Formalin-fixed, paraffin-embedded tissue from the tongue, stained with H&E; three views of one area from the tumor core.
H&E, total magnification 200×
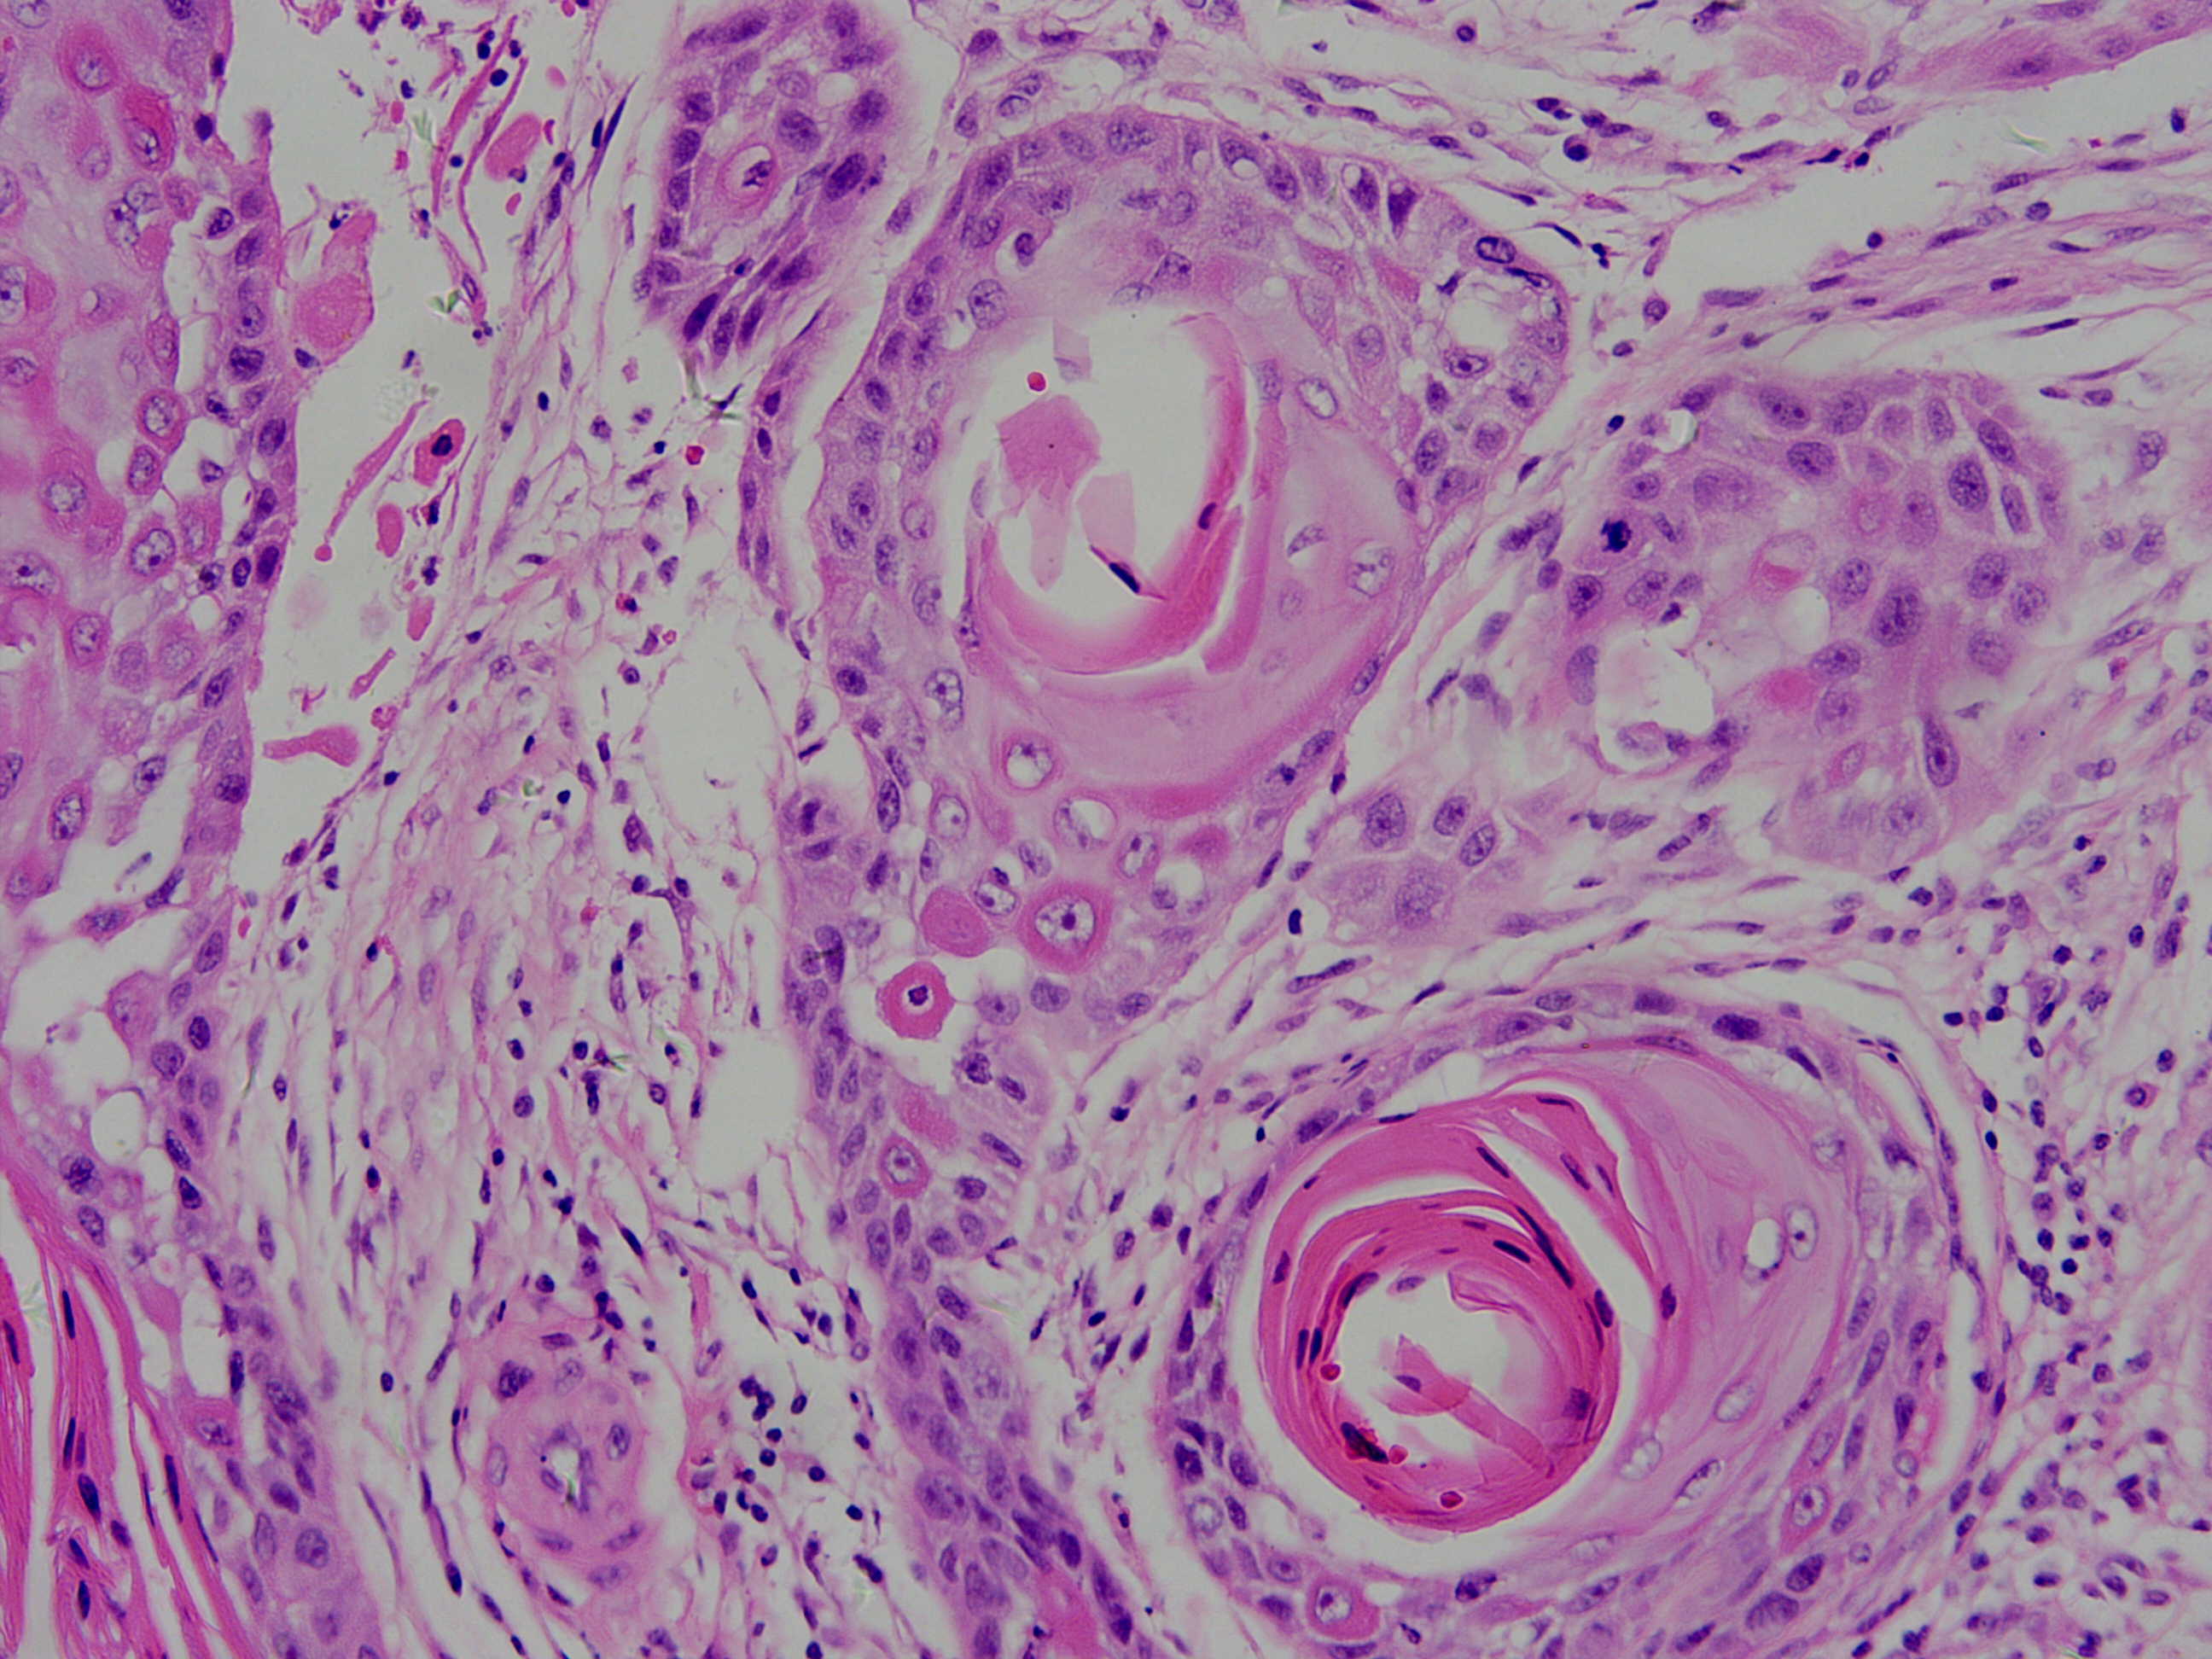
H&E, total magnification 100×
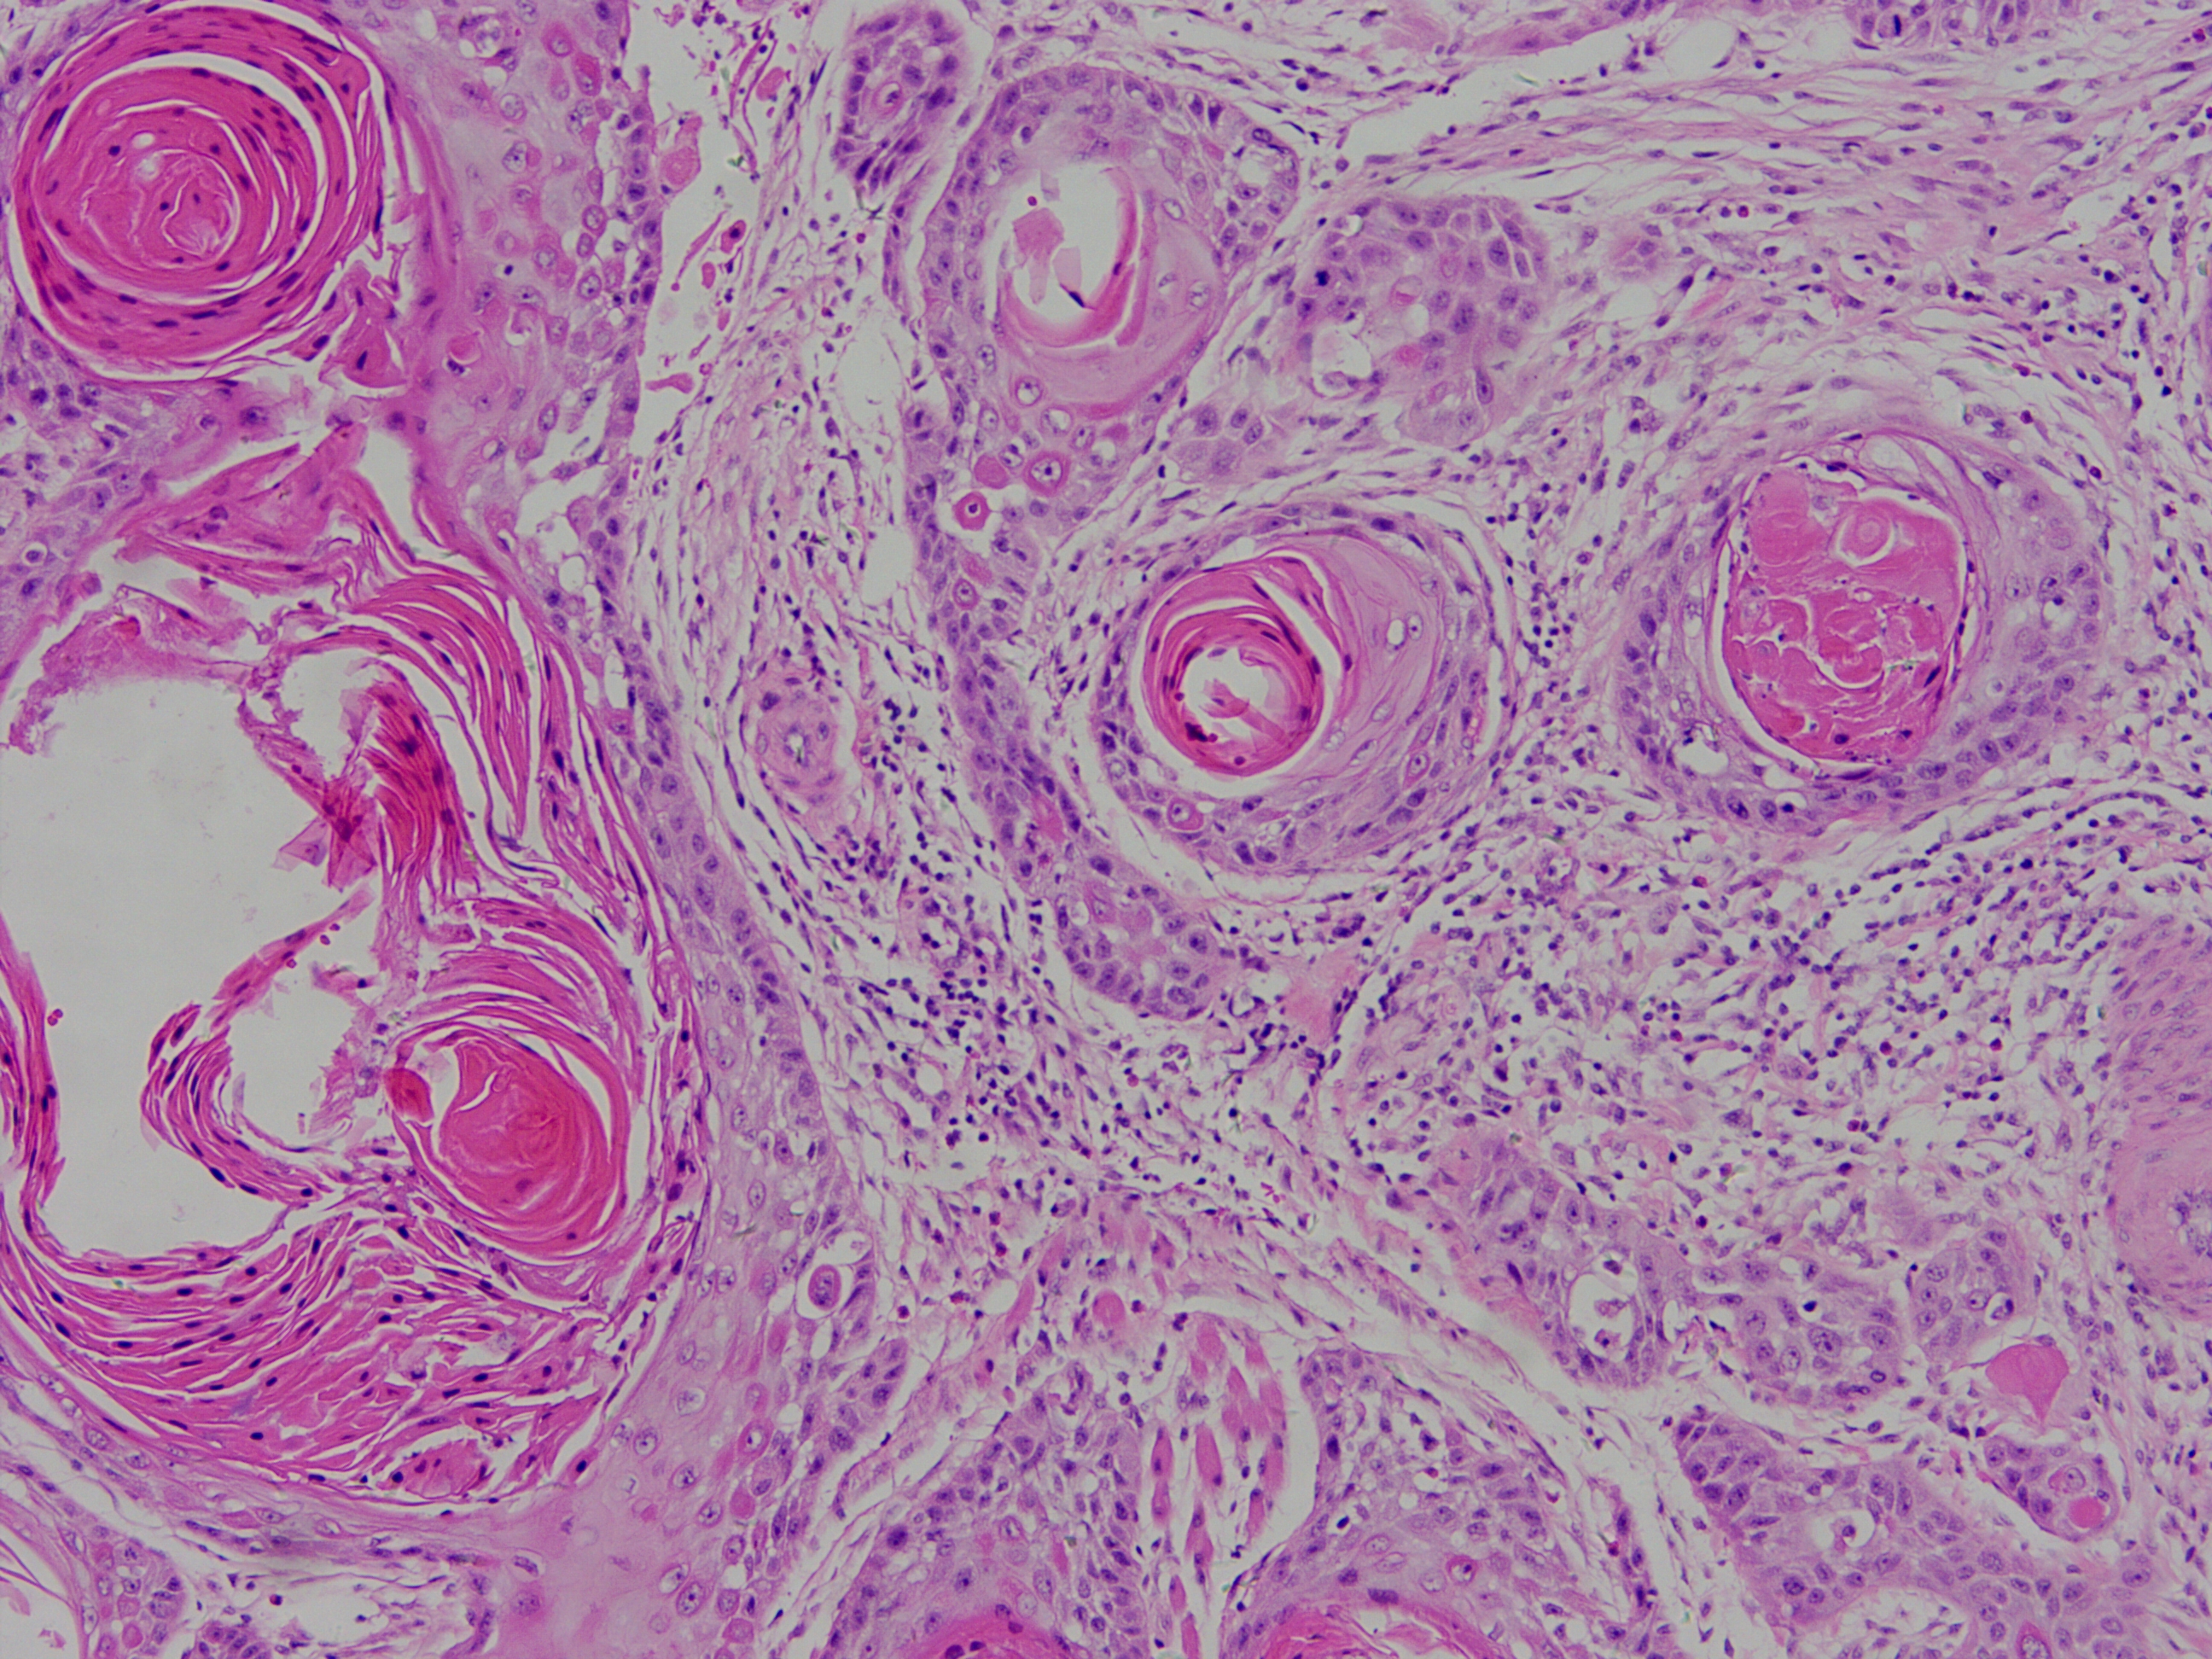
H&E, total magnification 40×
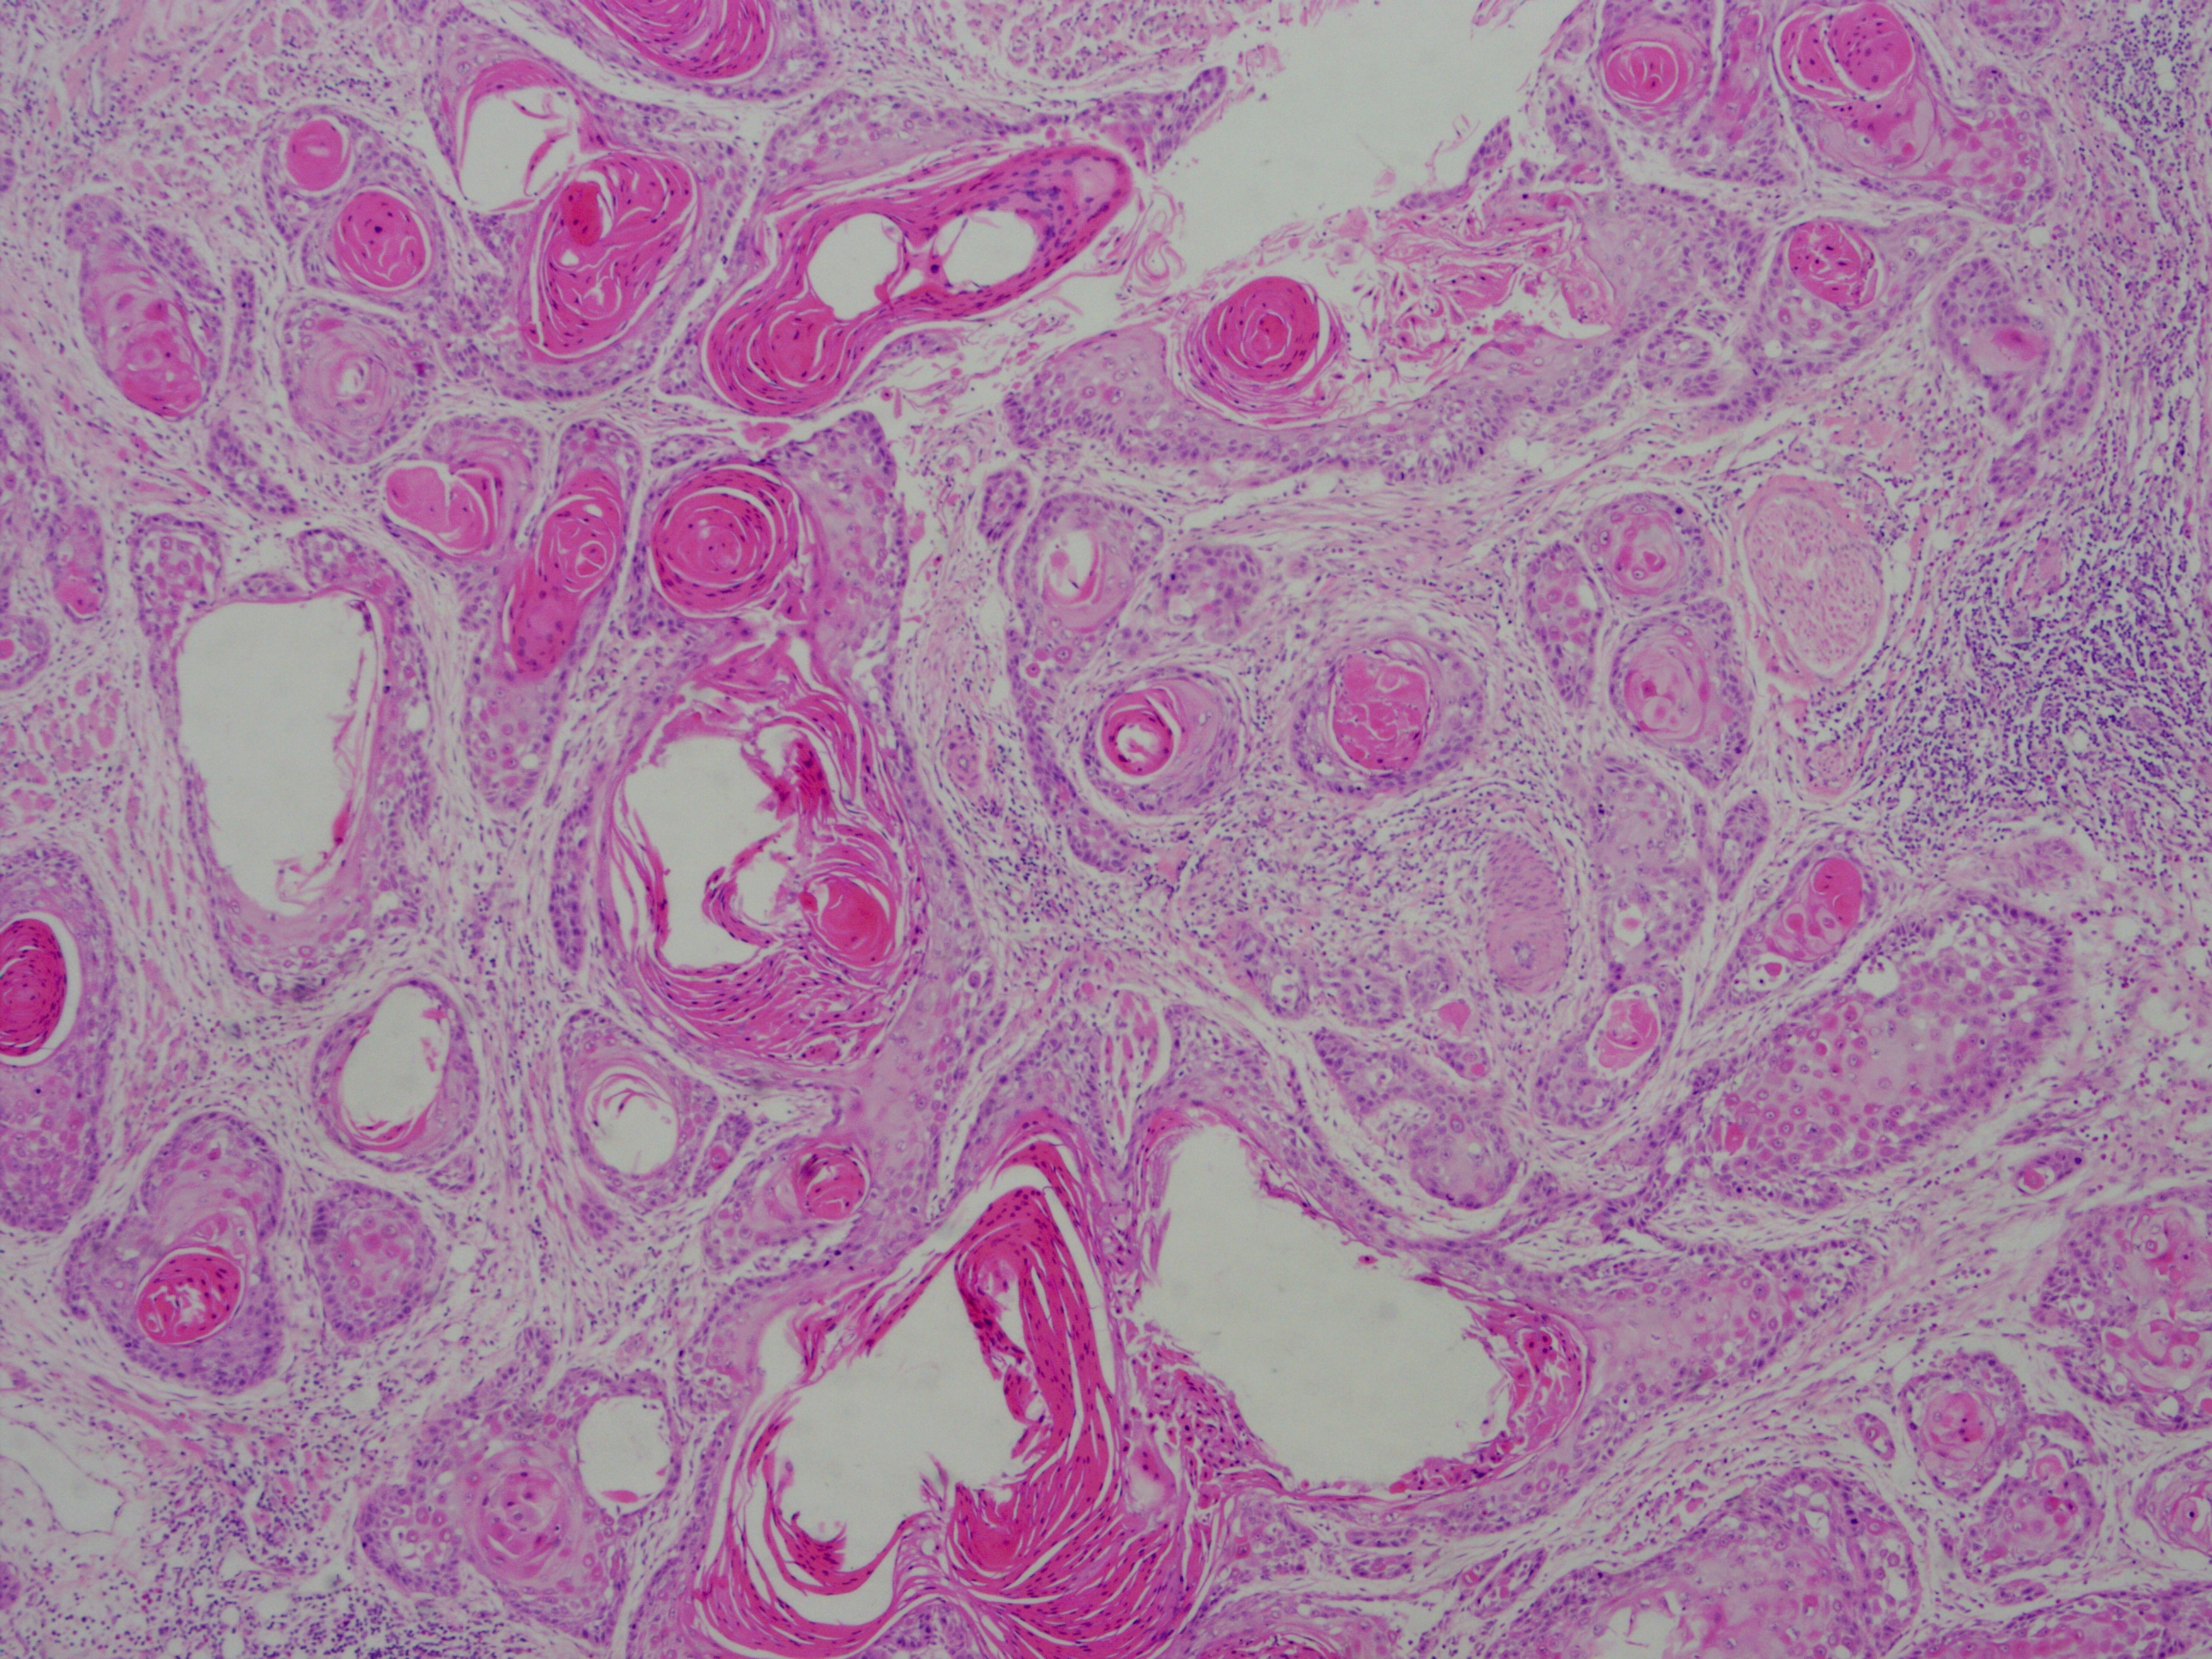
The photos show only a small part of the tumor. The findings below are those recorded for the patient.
The patient's tumor was reported as squamous cell carcinoma (SCC), well differentiated. Recorded findings include metastasis to head and neck lymph nodes. No evidence of perineural invasion (PNI) or vascular invasion is recorded. The record gives the surgical margin as negative.